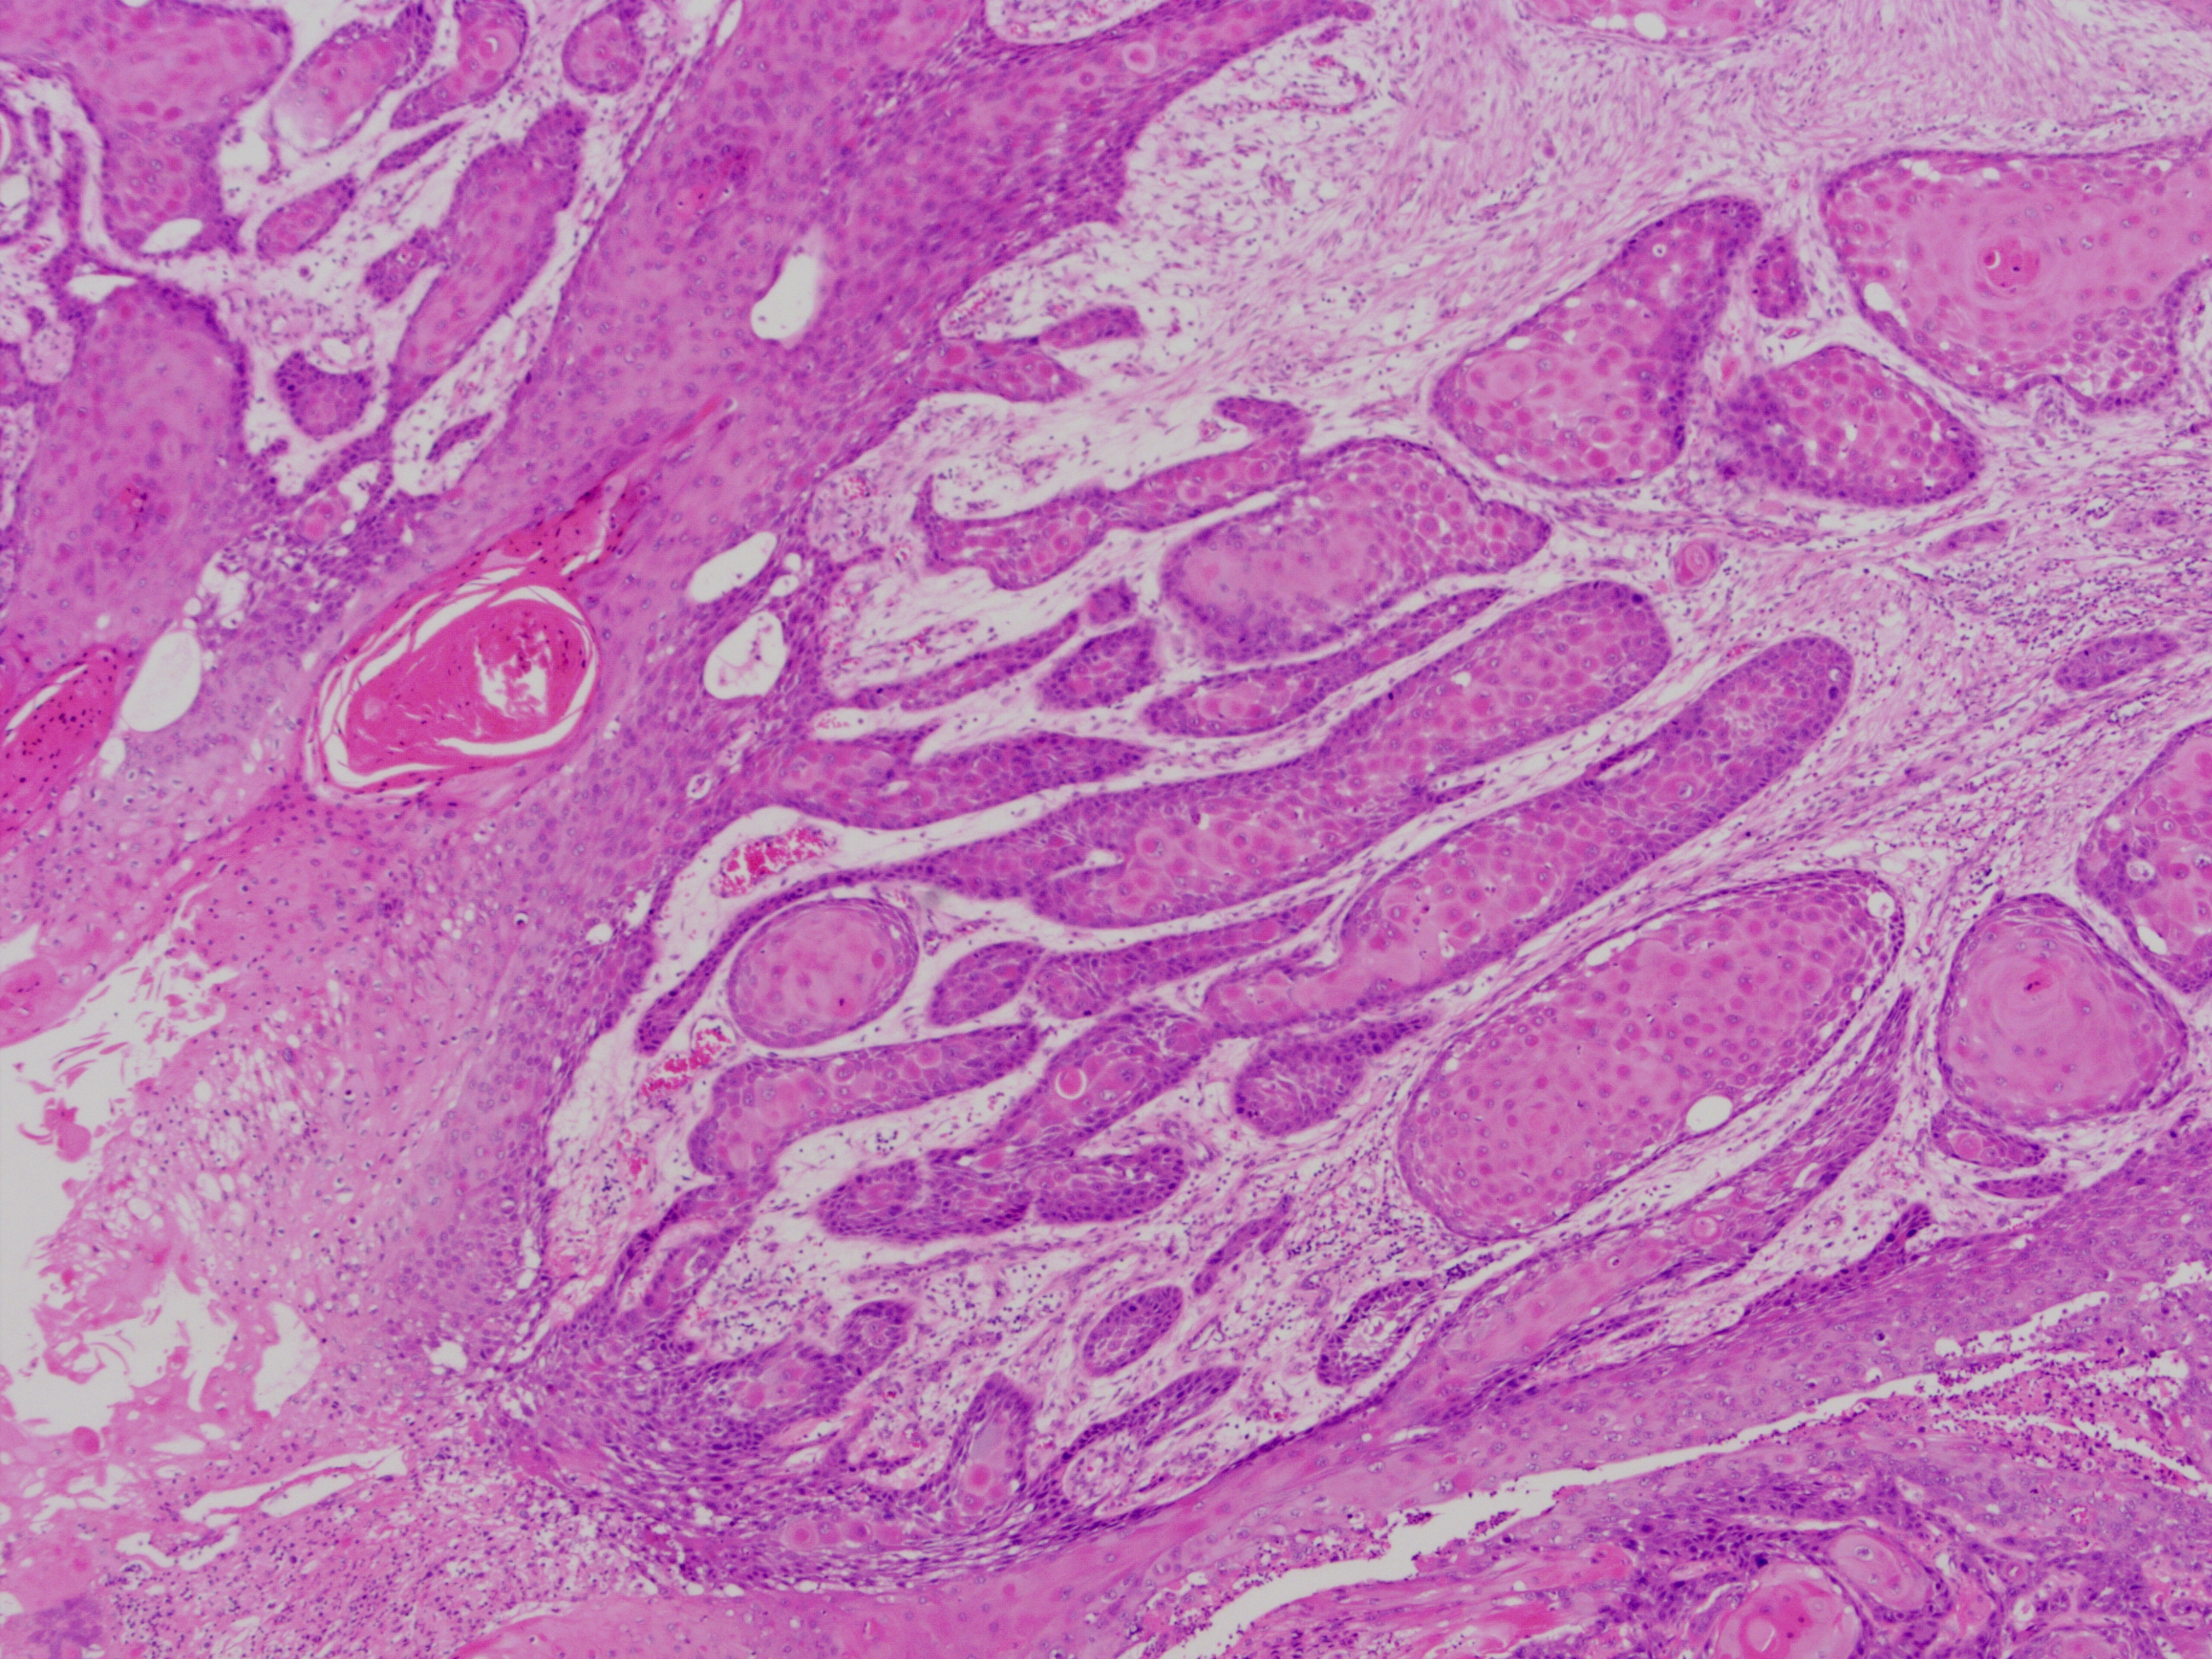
Above: 4× objective.
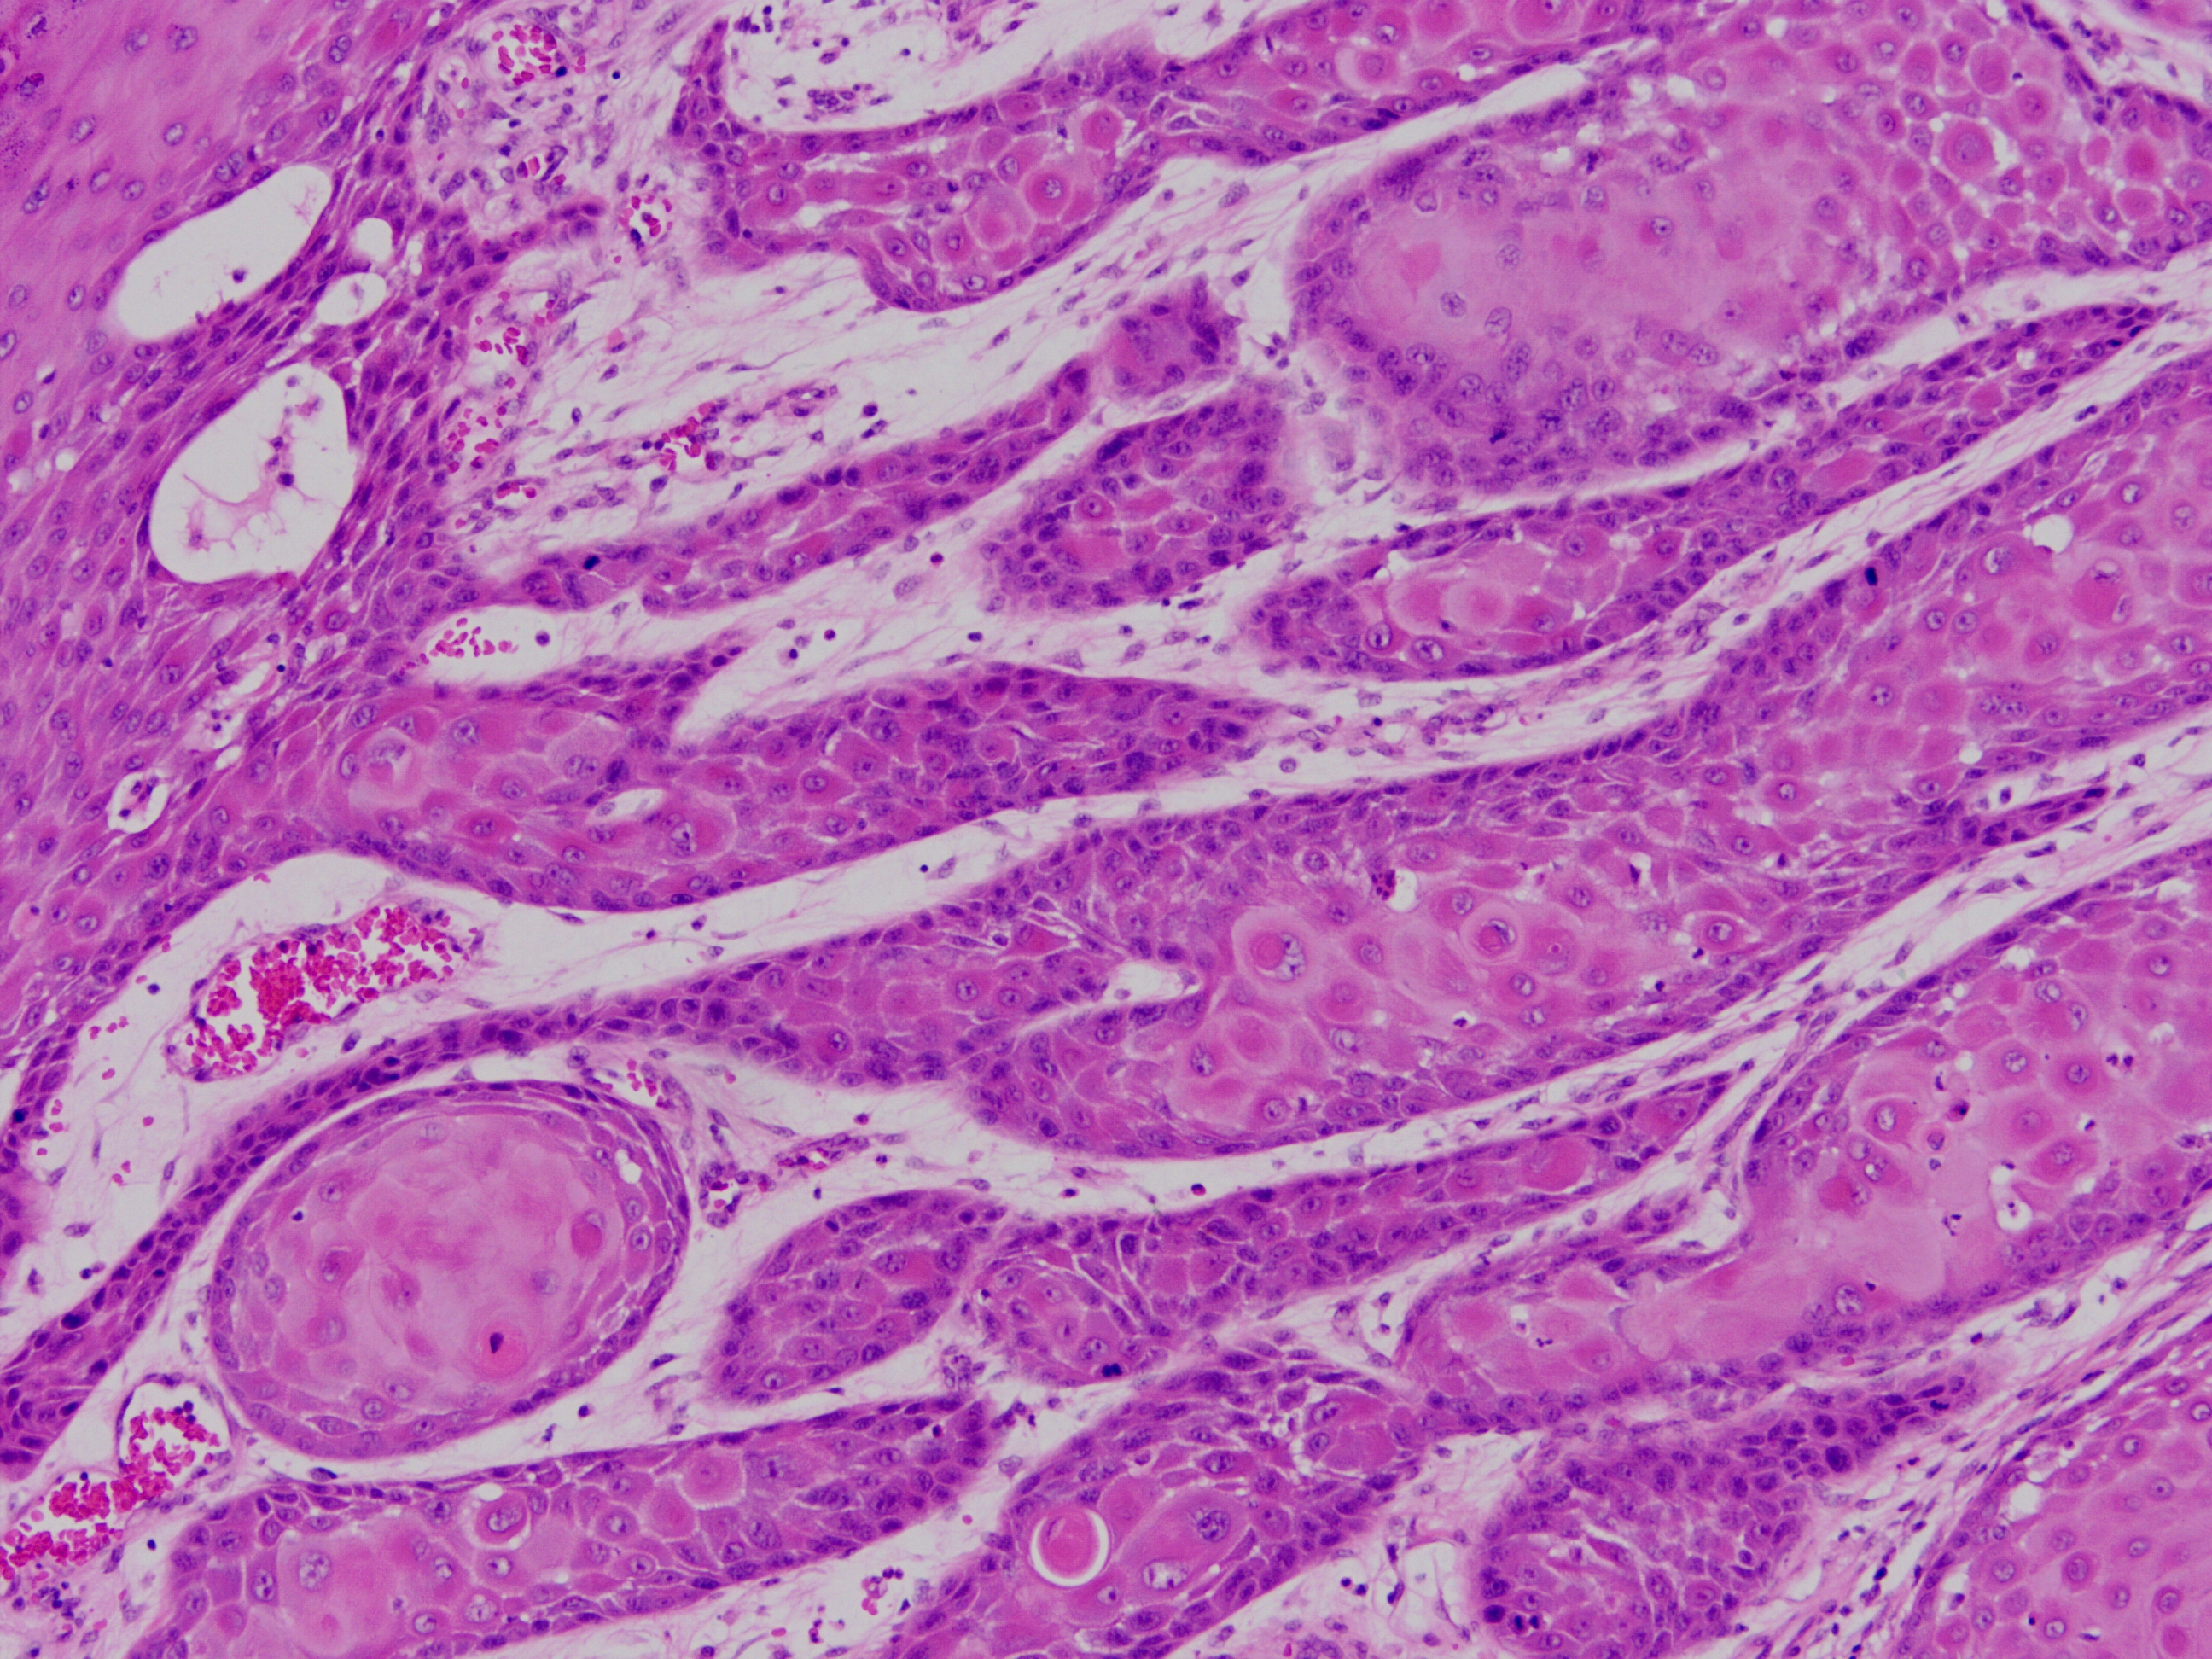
Above: 10× objective.
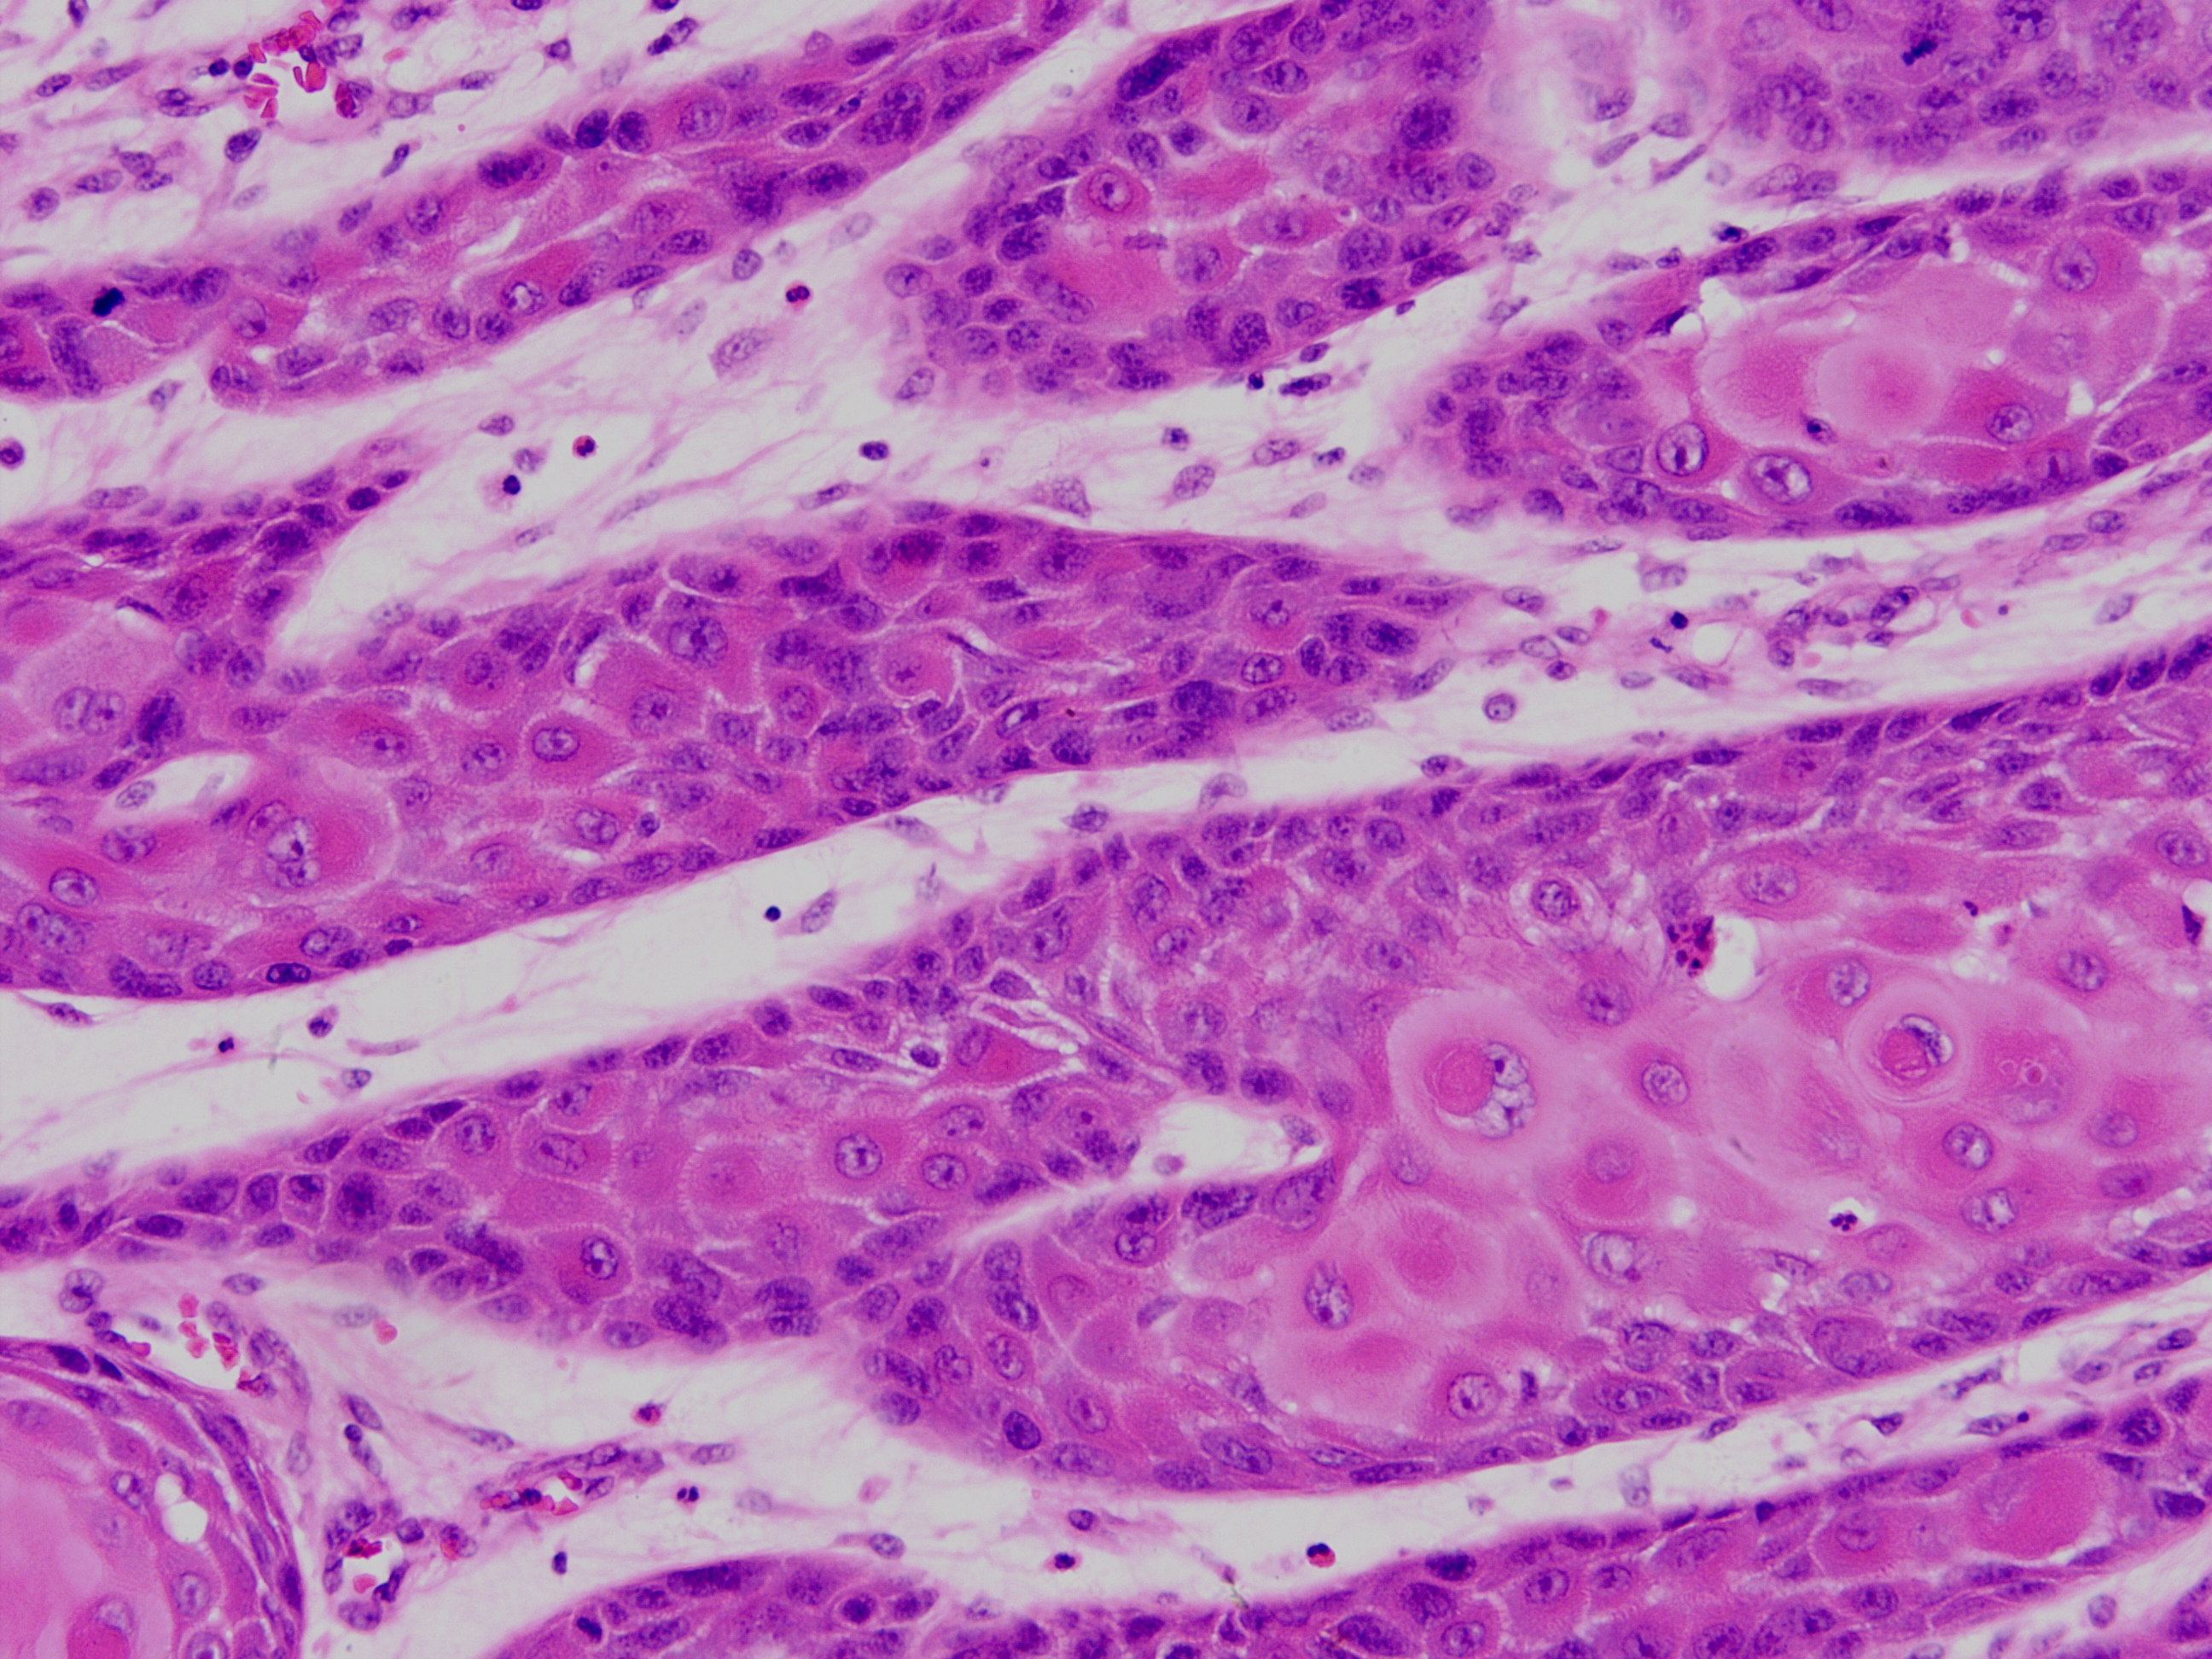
Above: 20× objective.
H&E-stained tissue from a patient who had surgery for a lesion of the gingiva or jaw. The photos show the core of the tumor.
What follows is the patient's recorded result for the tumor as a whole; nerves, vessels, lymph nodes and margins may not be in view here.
Diagnosis: squamous cell carcinoma
Differentiation: moderately differentiated
Intravascular tumor emboli: not noted
Perineural invasion: not noted
Metastasis to head and neck lymph nodes: noted
Surgical margin: clear of tumor